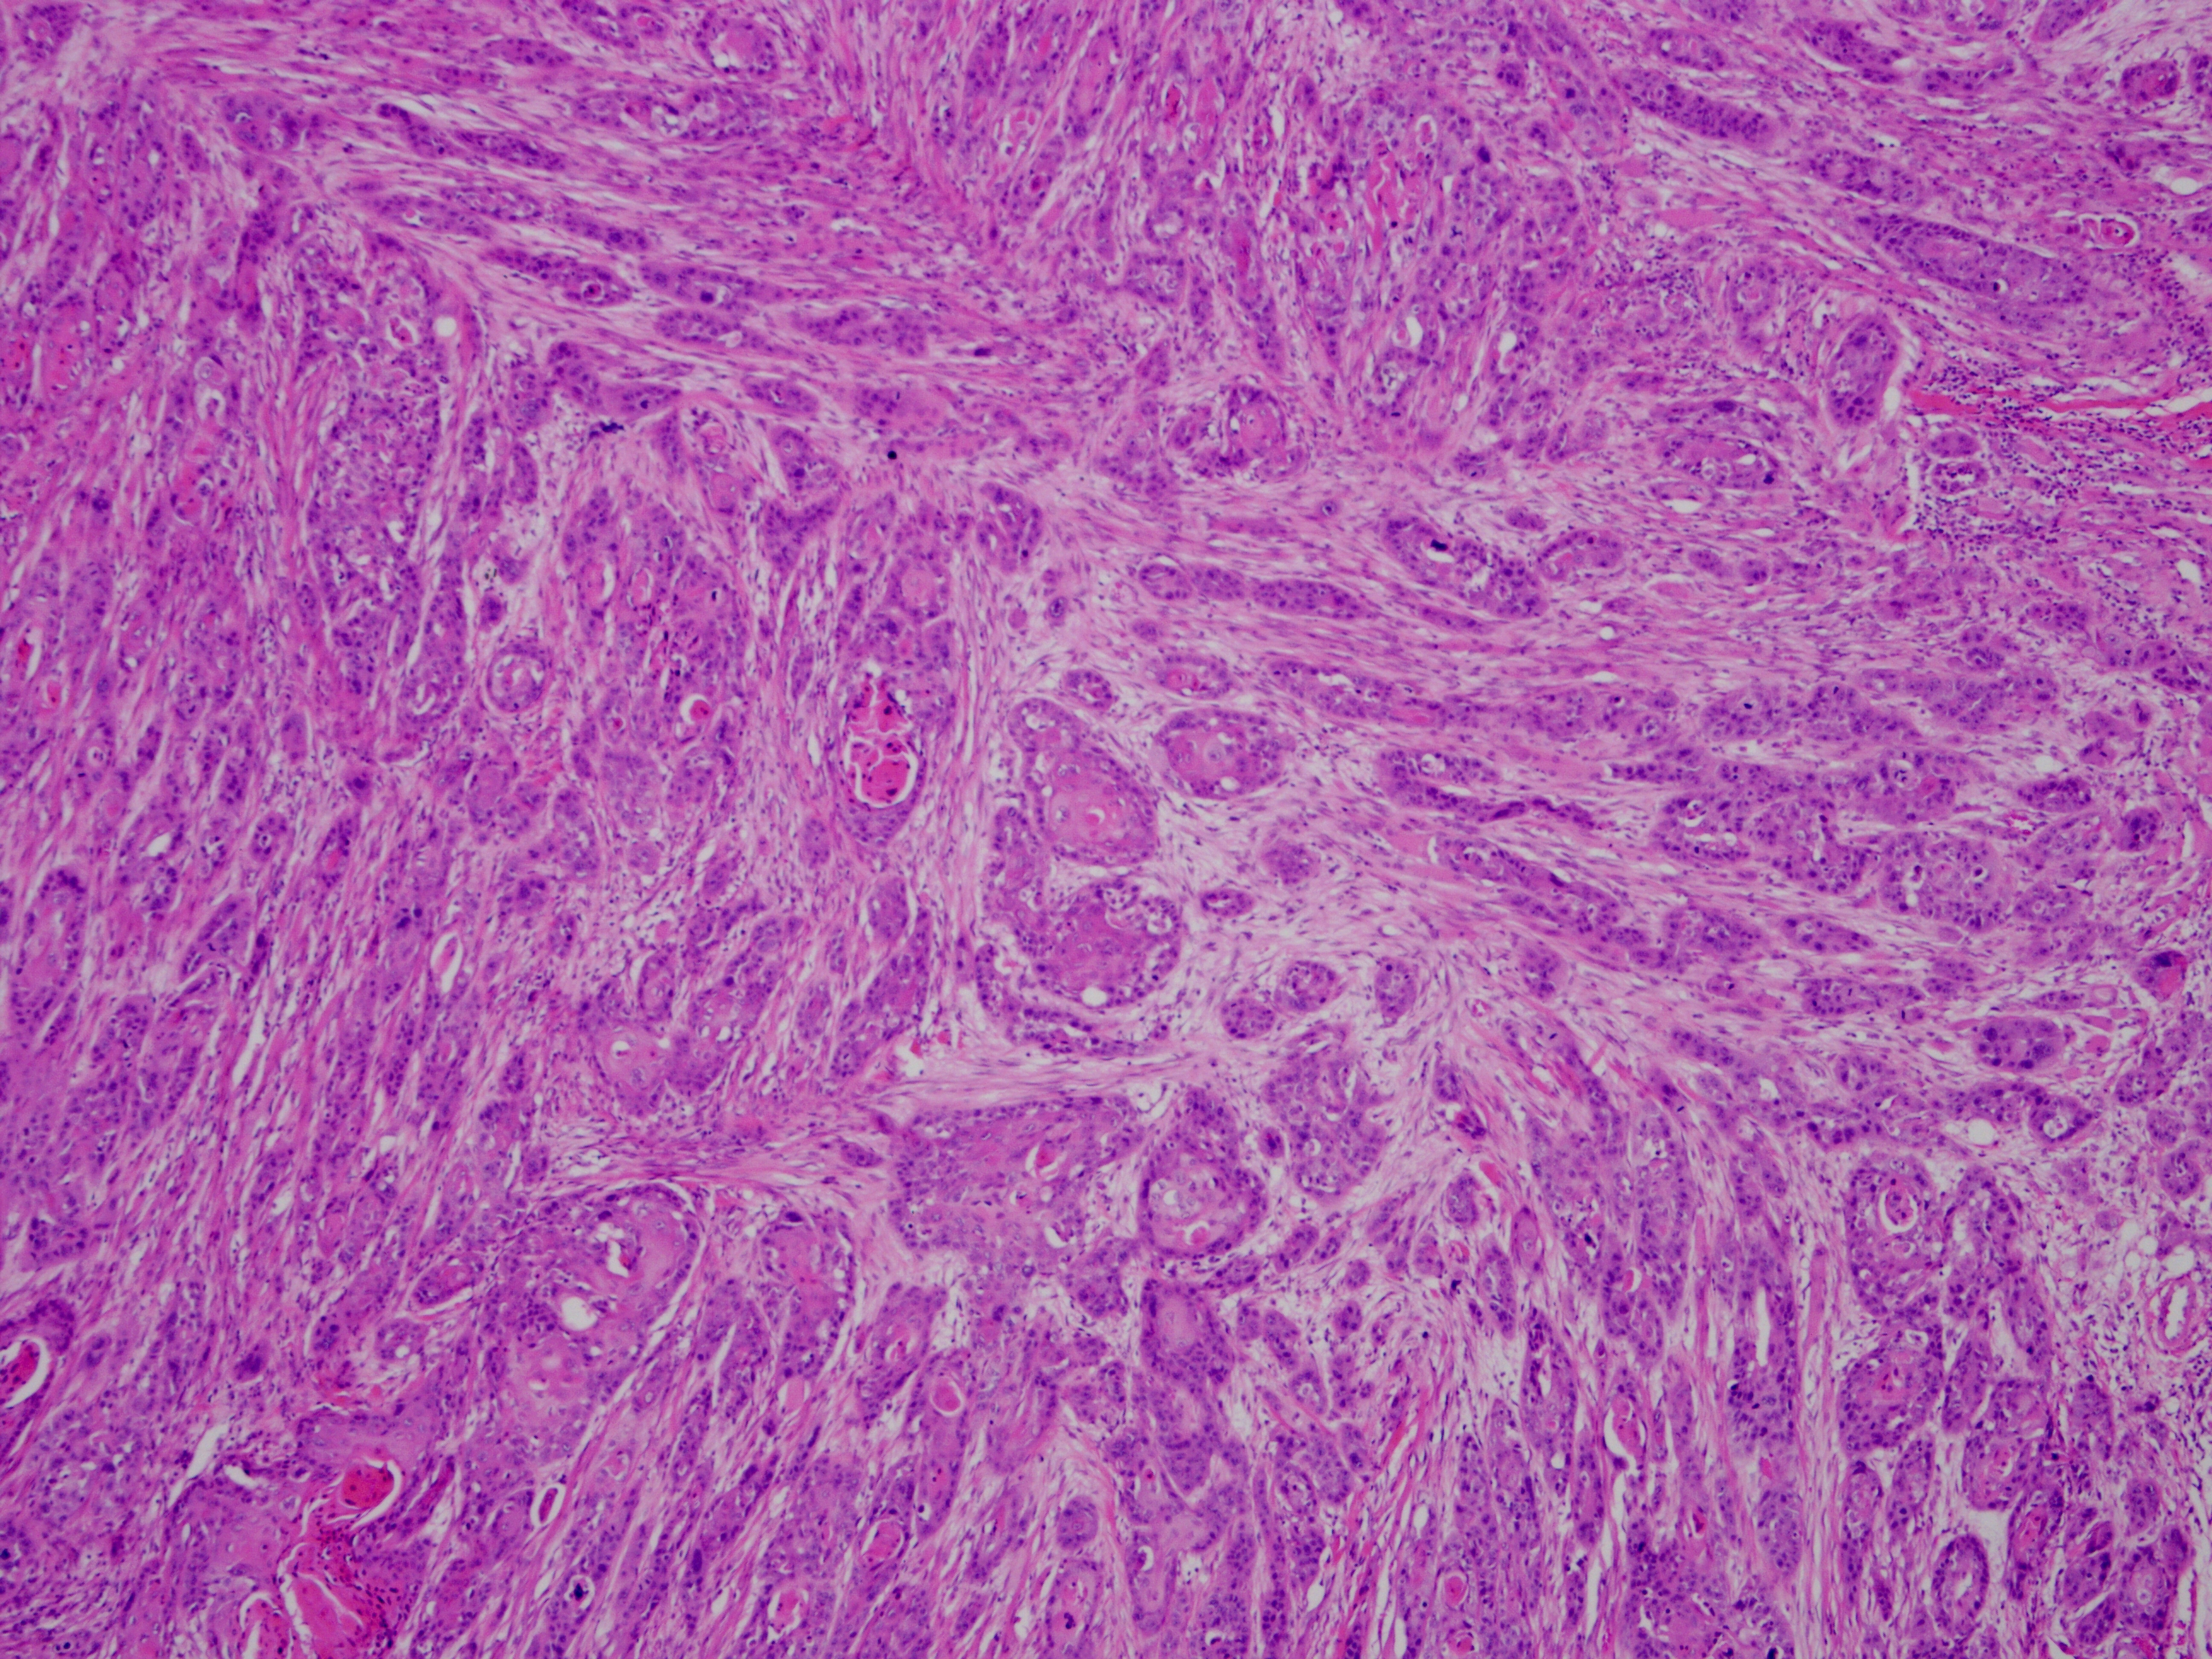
Image 1: H&E stain, total magnification 40×.
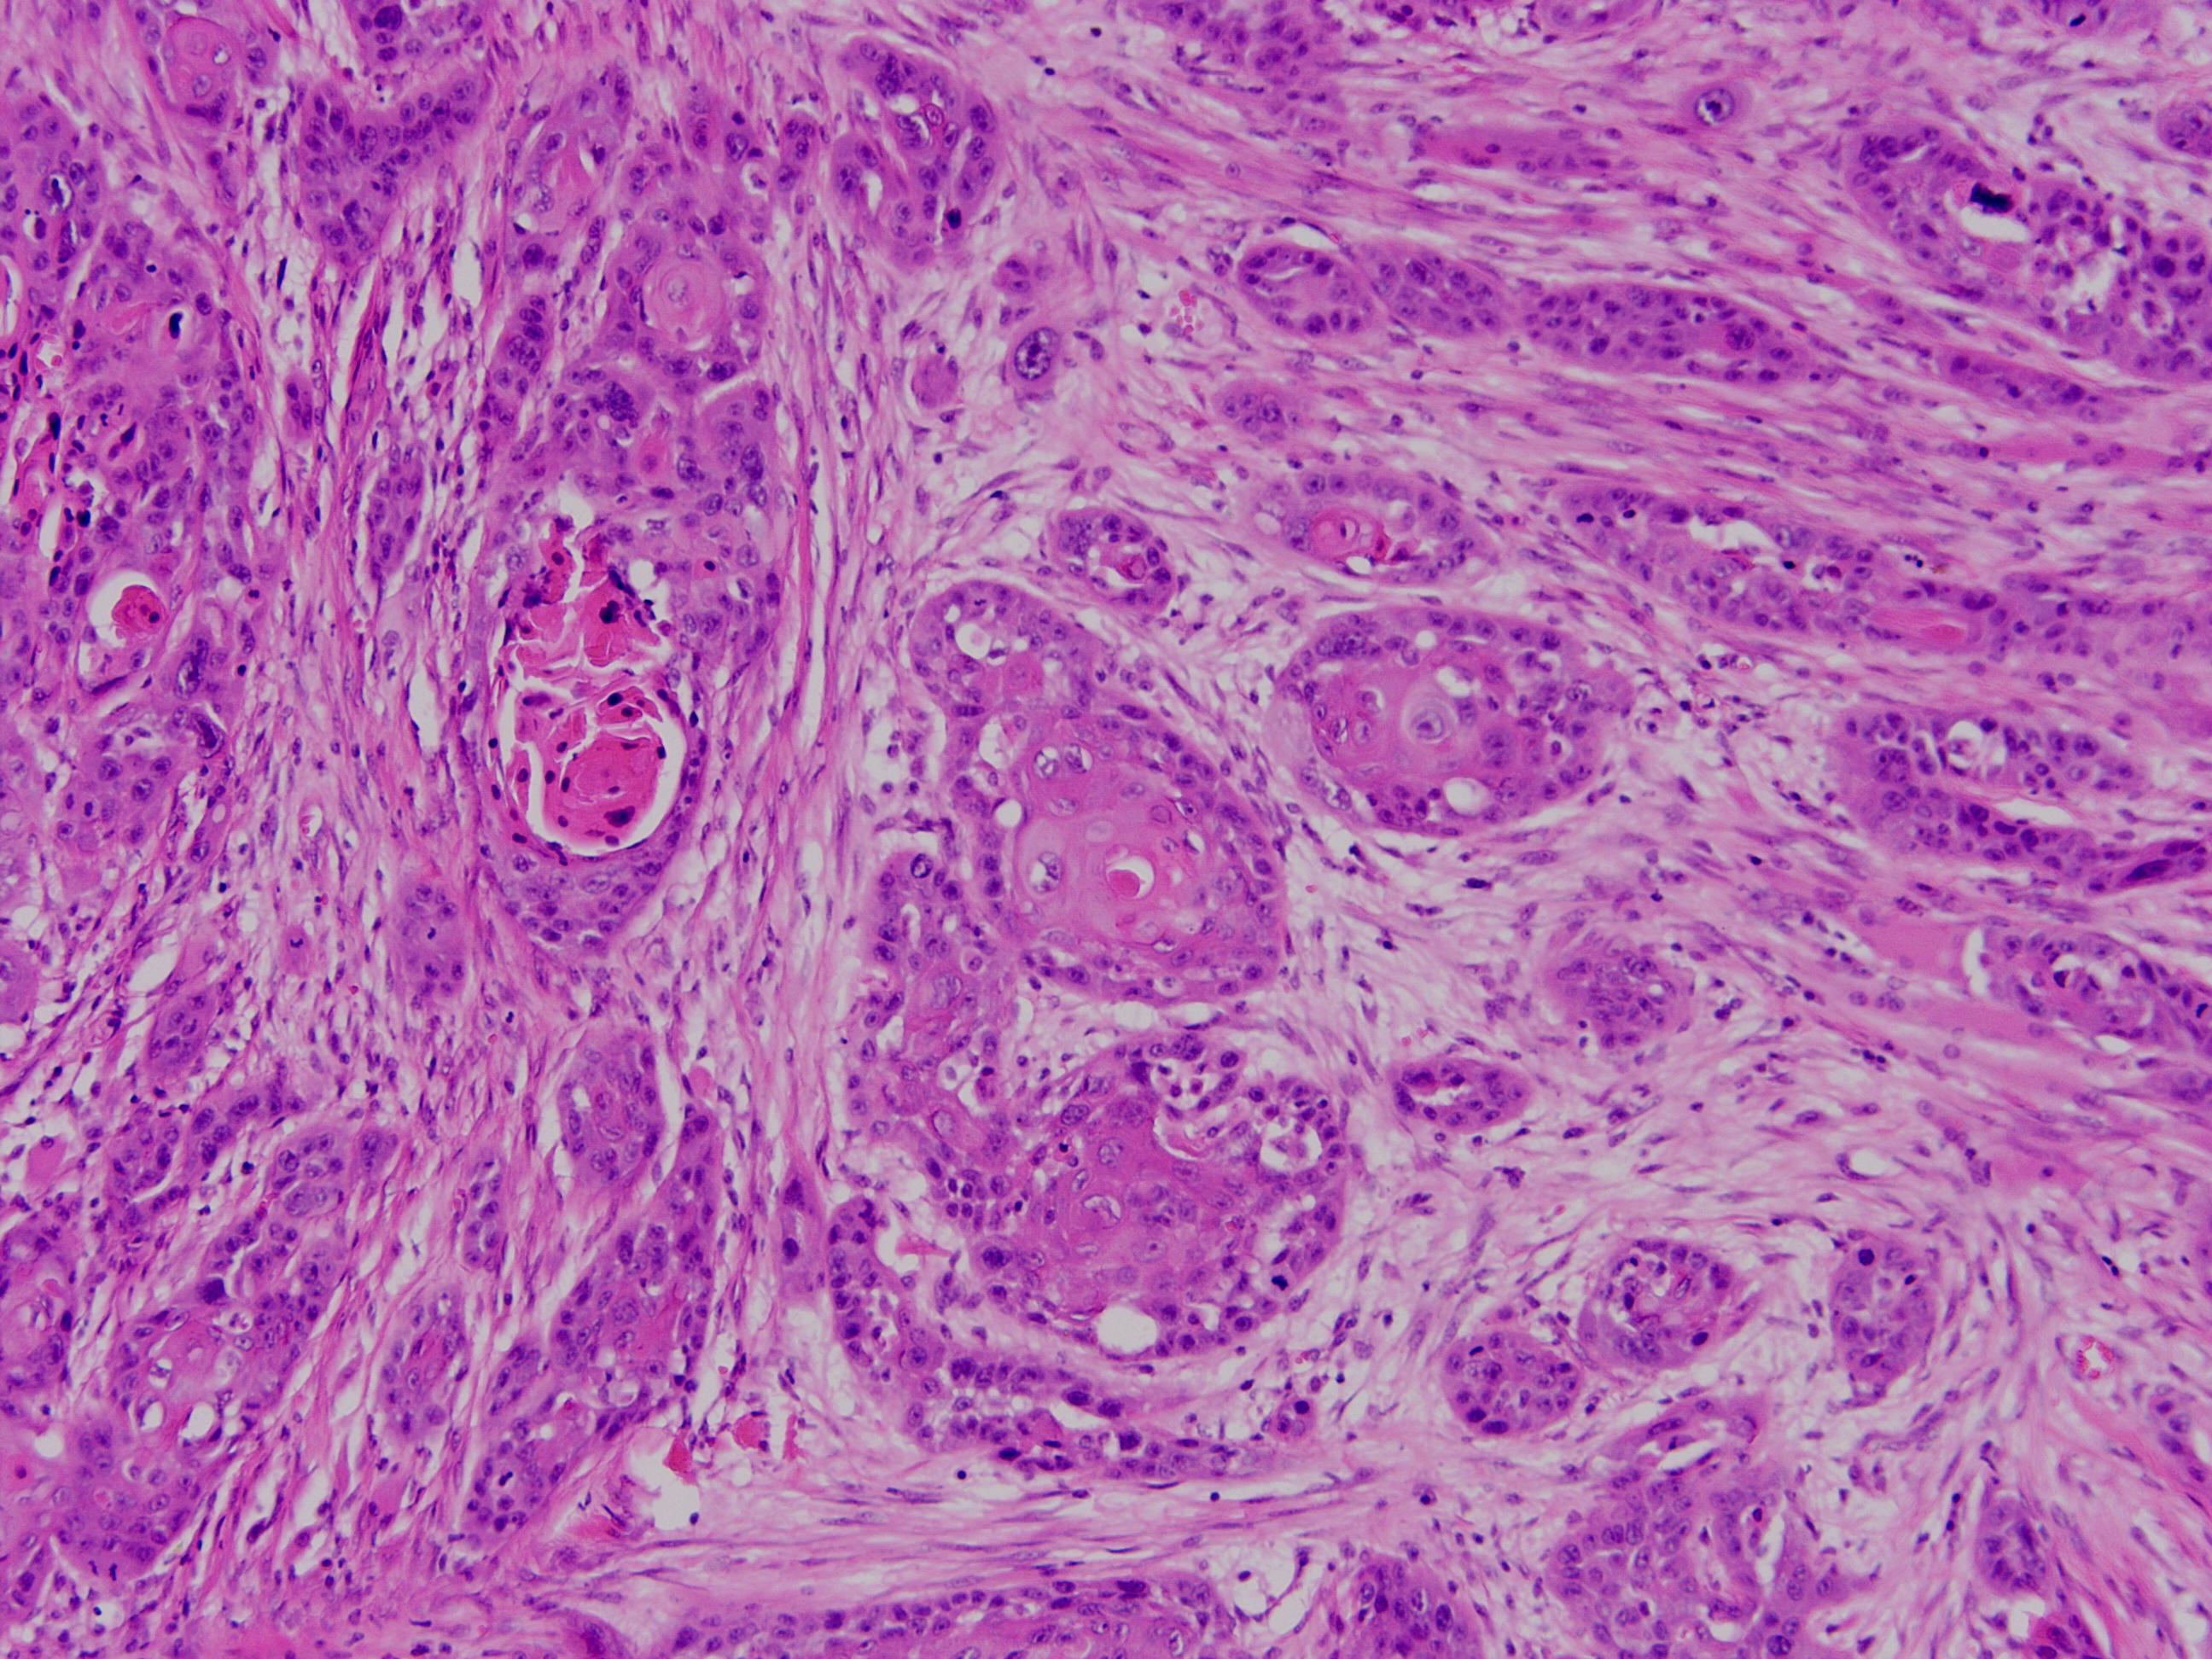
Image 2: H&E stain, total magnification 100×.
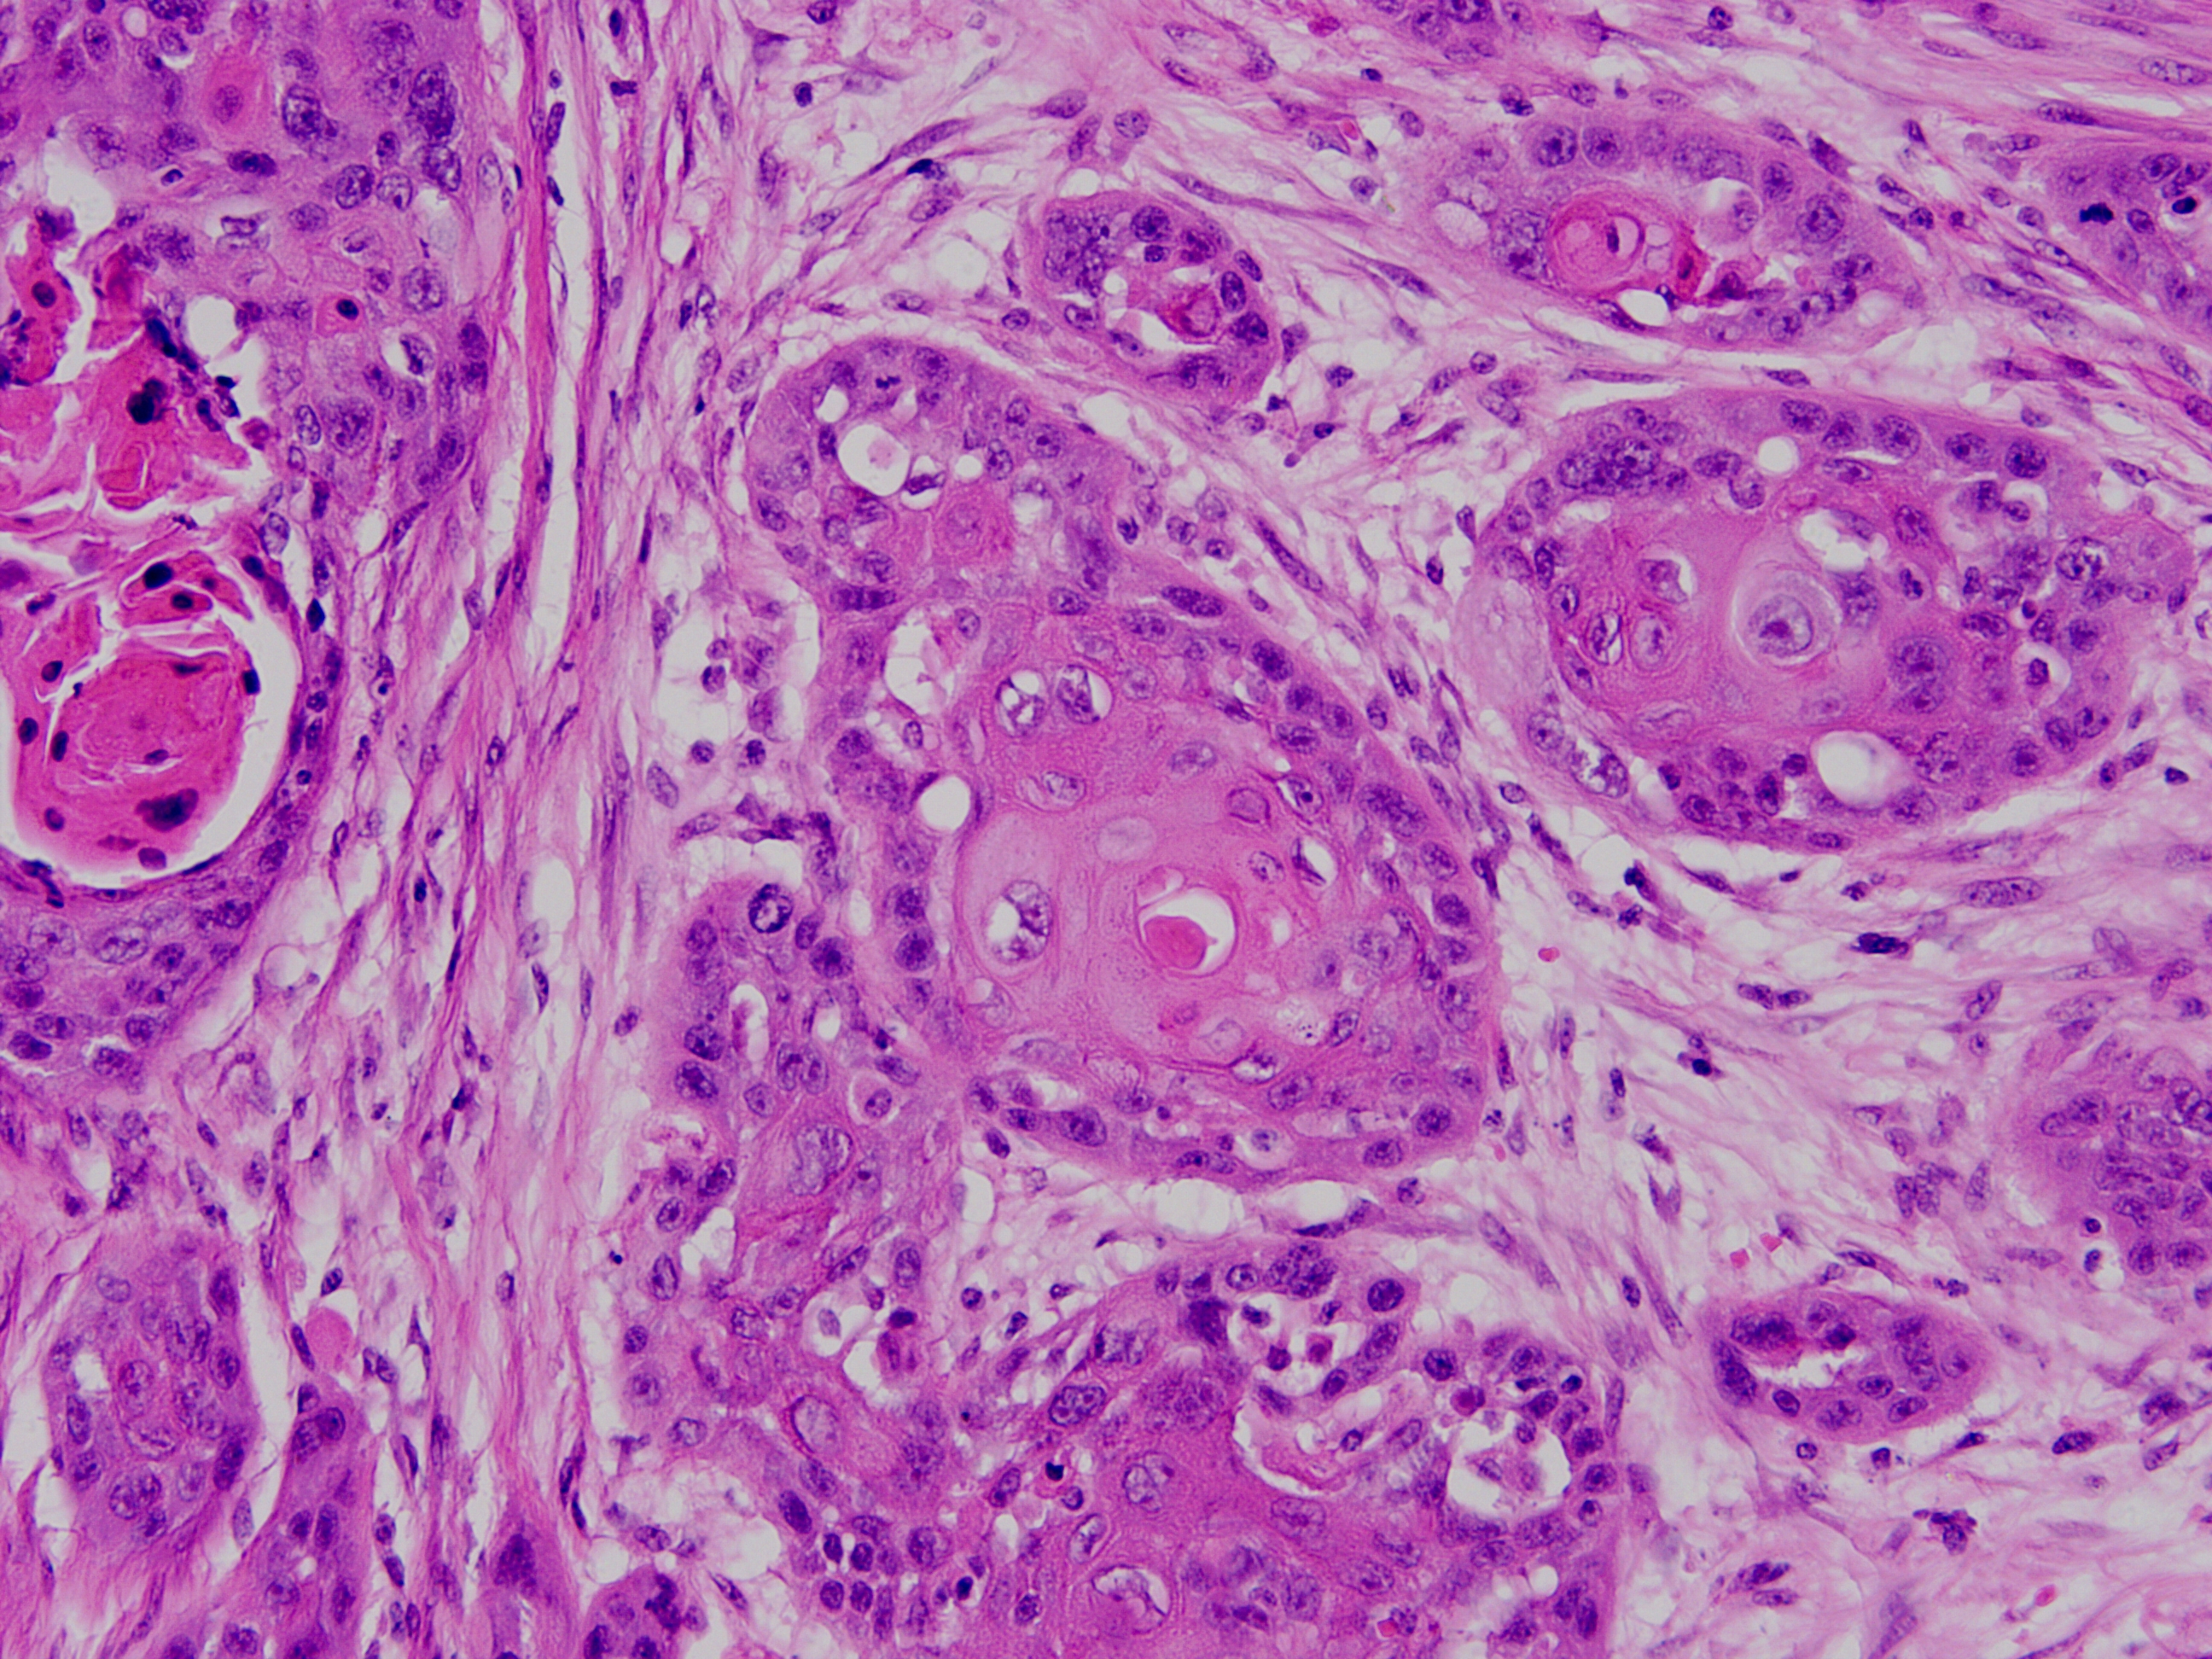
Image 3: H&E stain, total magnification 200×.
Three views of one area: a lesion removed from the tongue, stained with H&E, showing the core of the tumor.
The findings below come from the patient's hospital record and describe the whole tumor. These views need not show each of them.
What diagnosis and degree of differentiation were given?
Moderately differentiated squamous cell carcinoma of the tongue.
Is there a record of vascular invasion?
Yes, this was recorded.
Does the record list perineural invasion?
Yes.
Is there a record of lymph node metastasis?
Yes.
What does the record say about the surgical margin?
Clear of tumor.